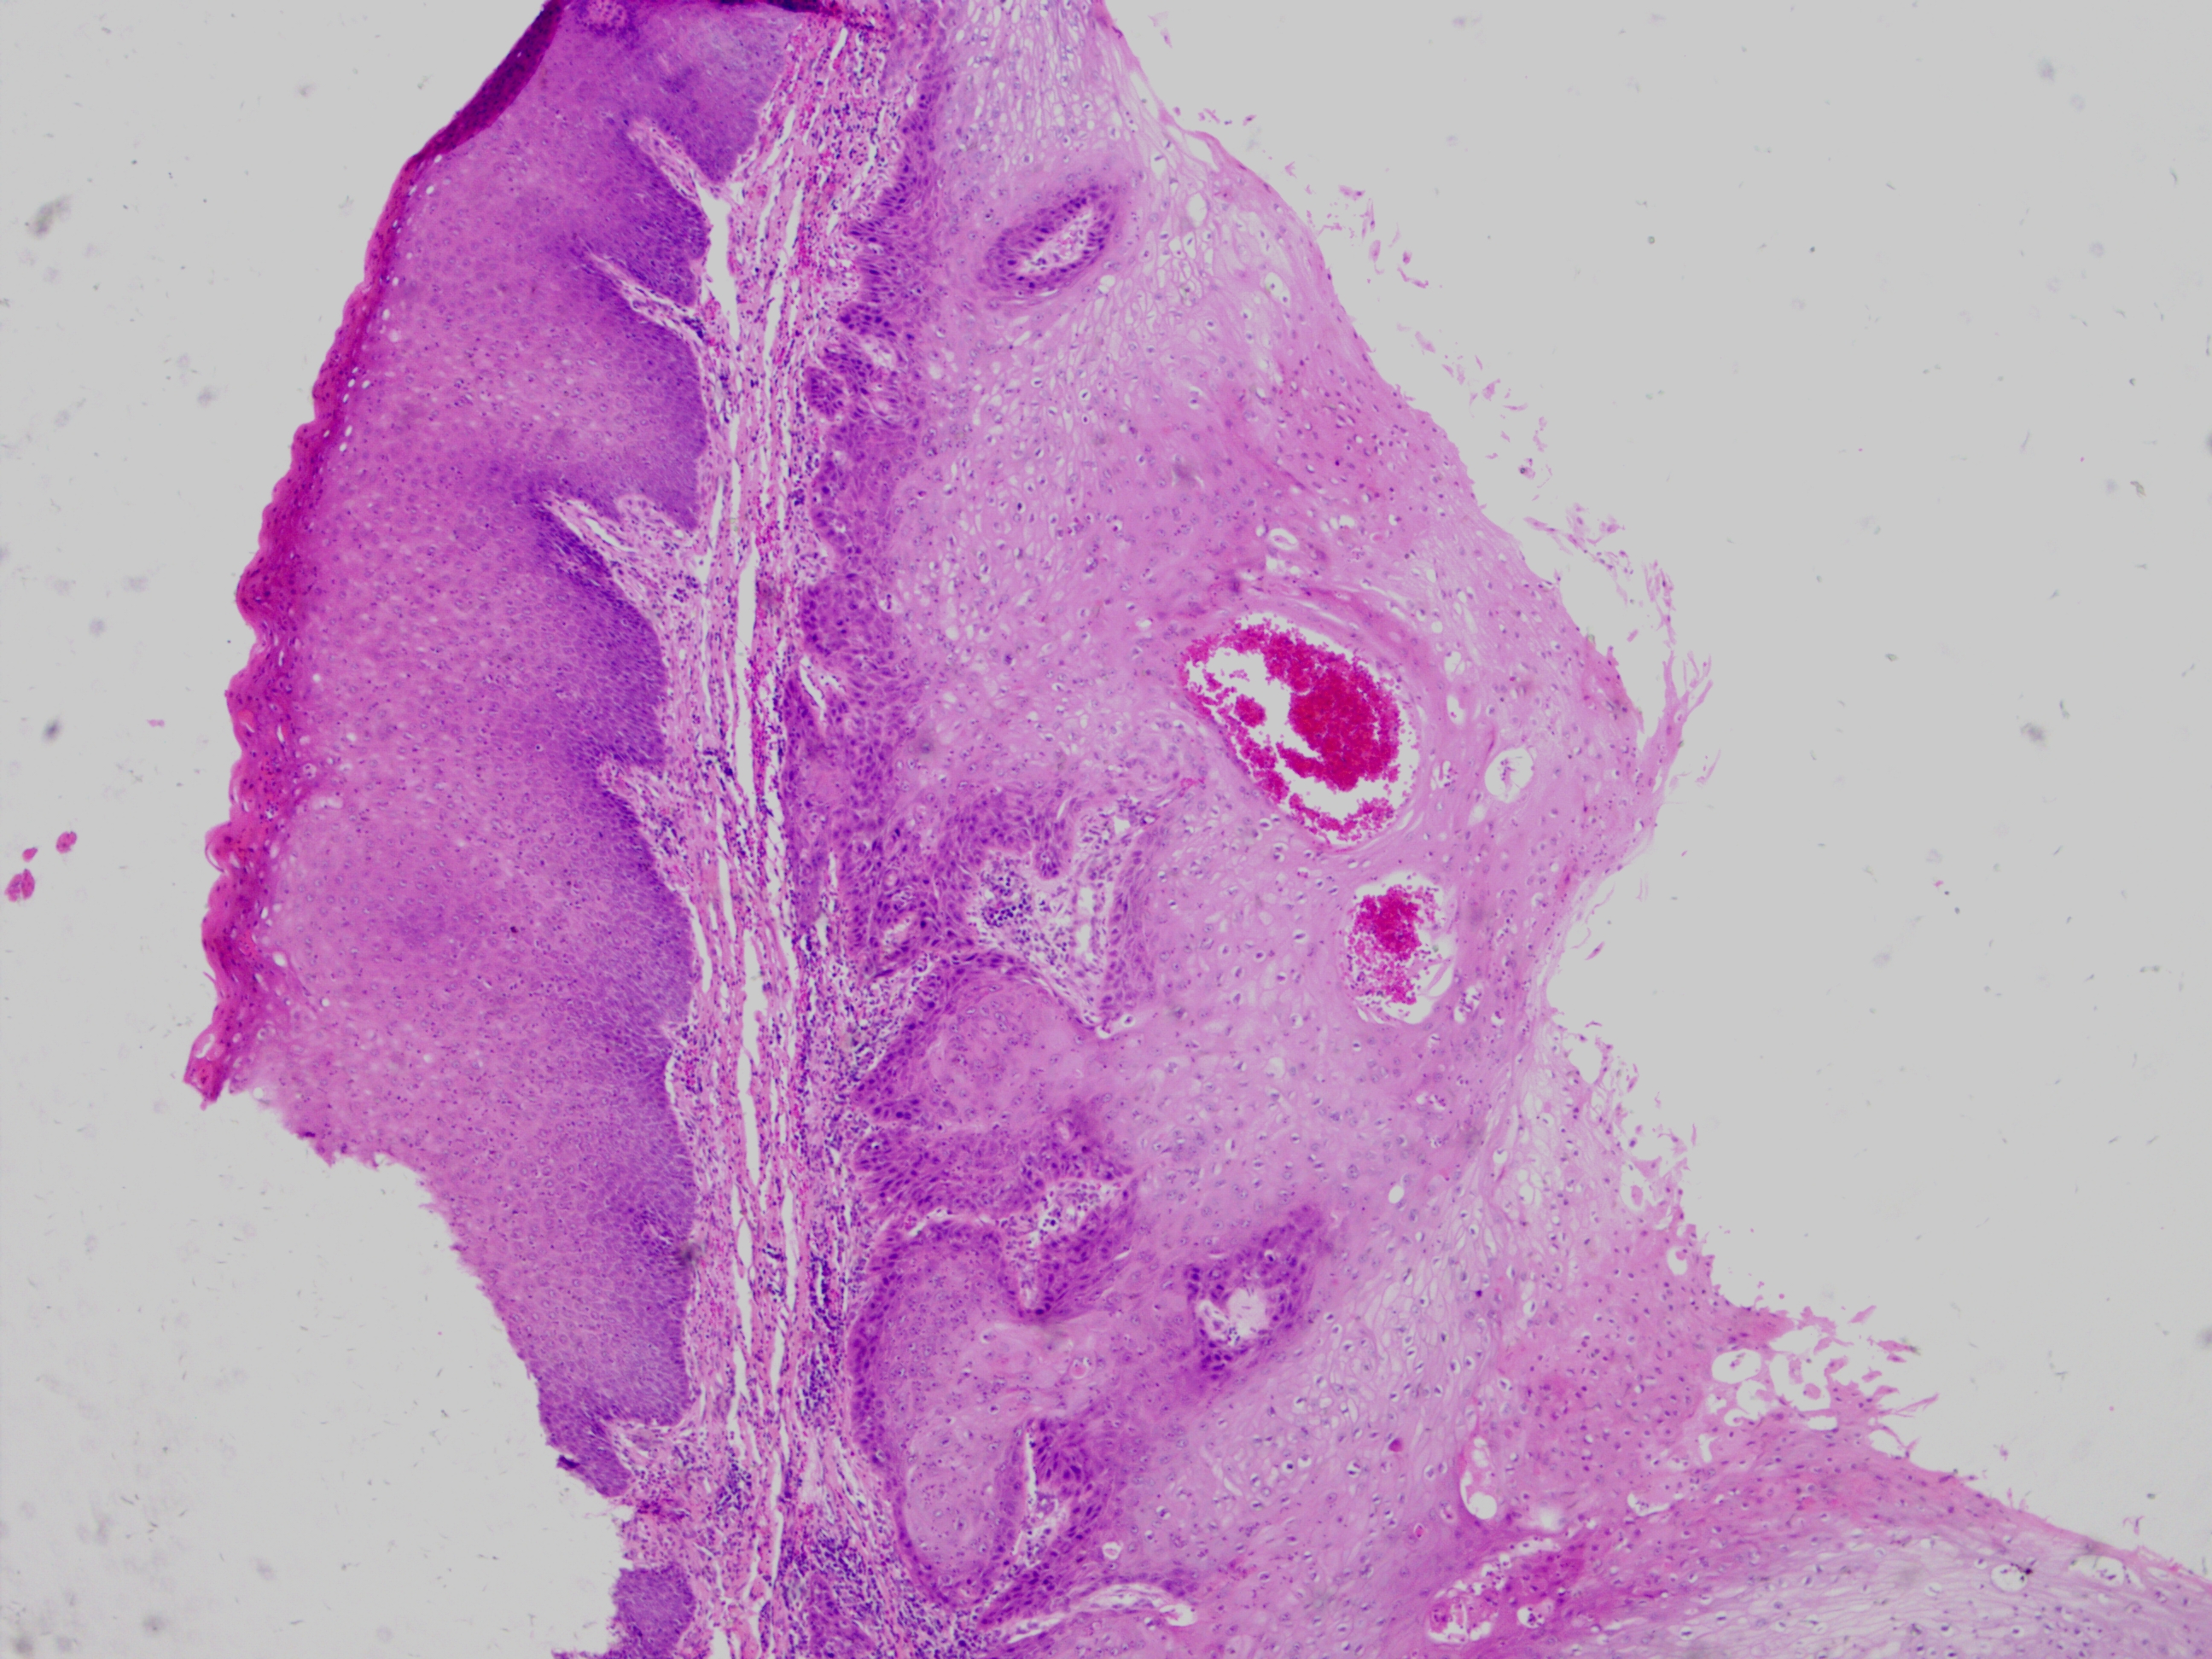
Figure 1. H&E, total magnification 40×.
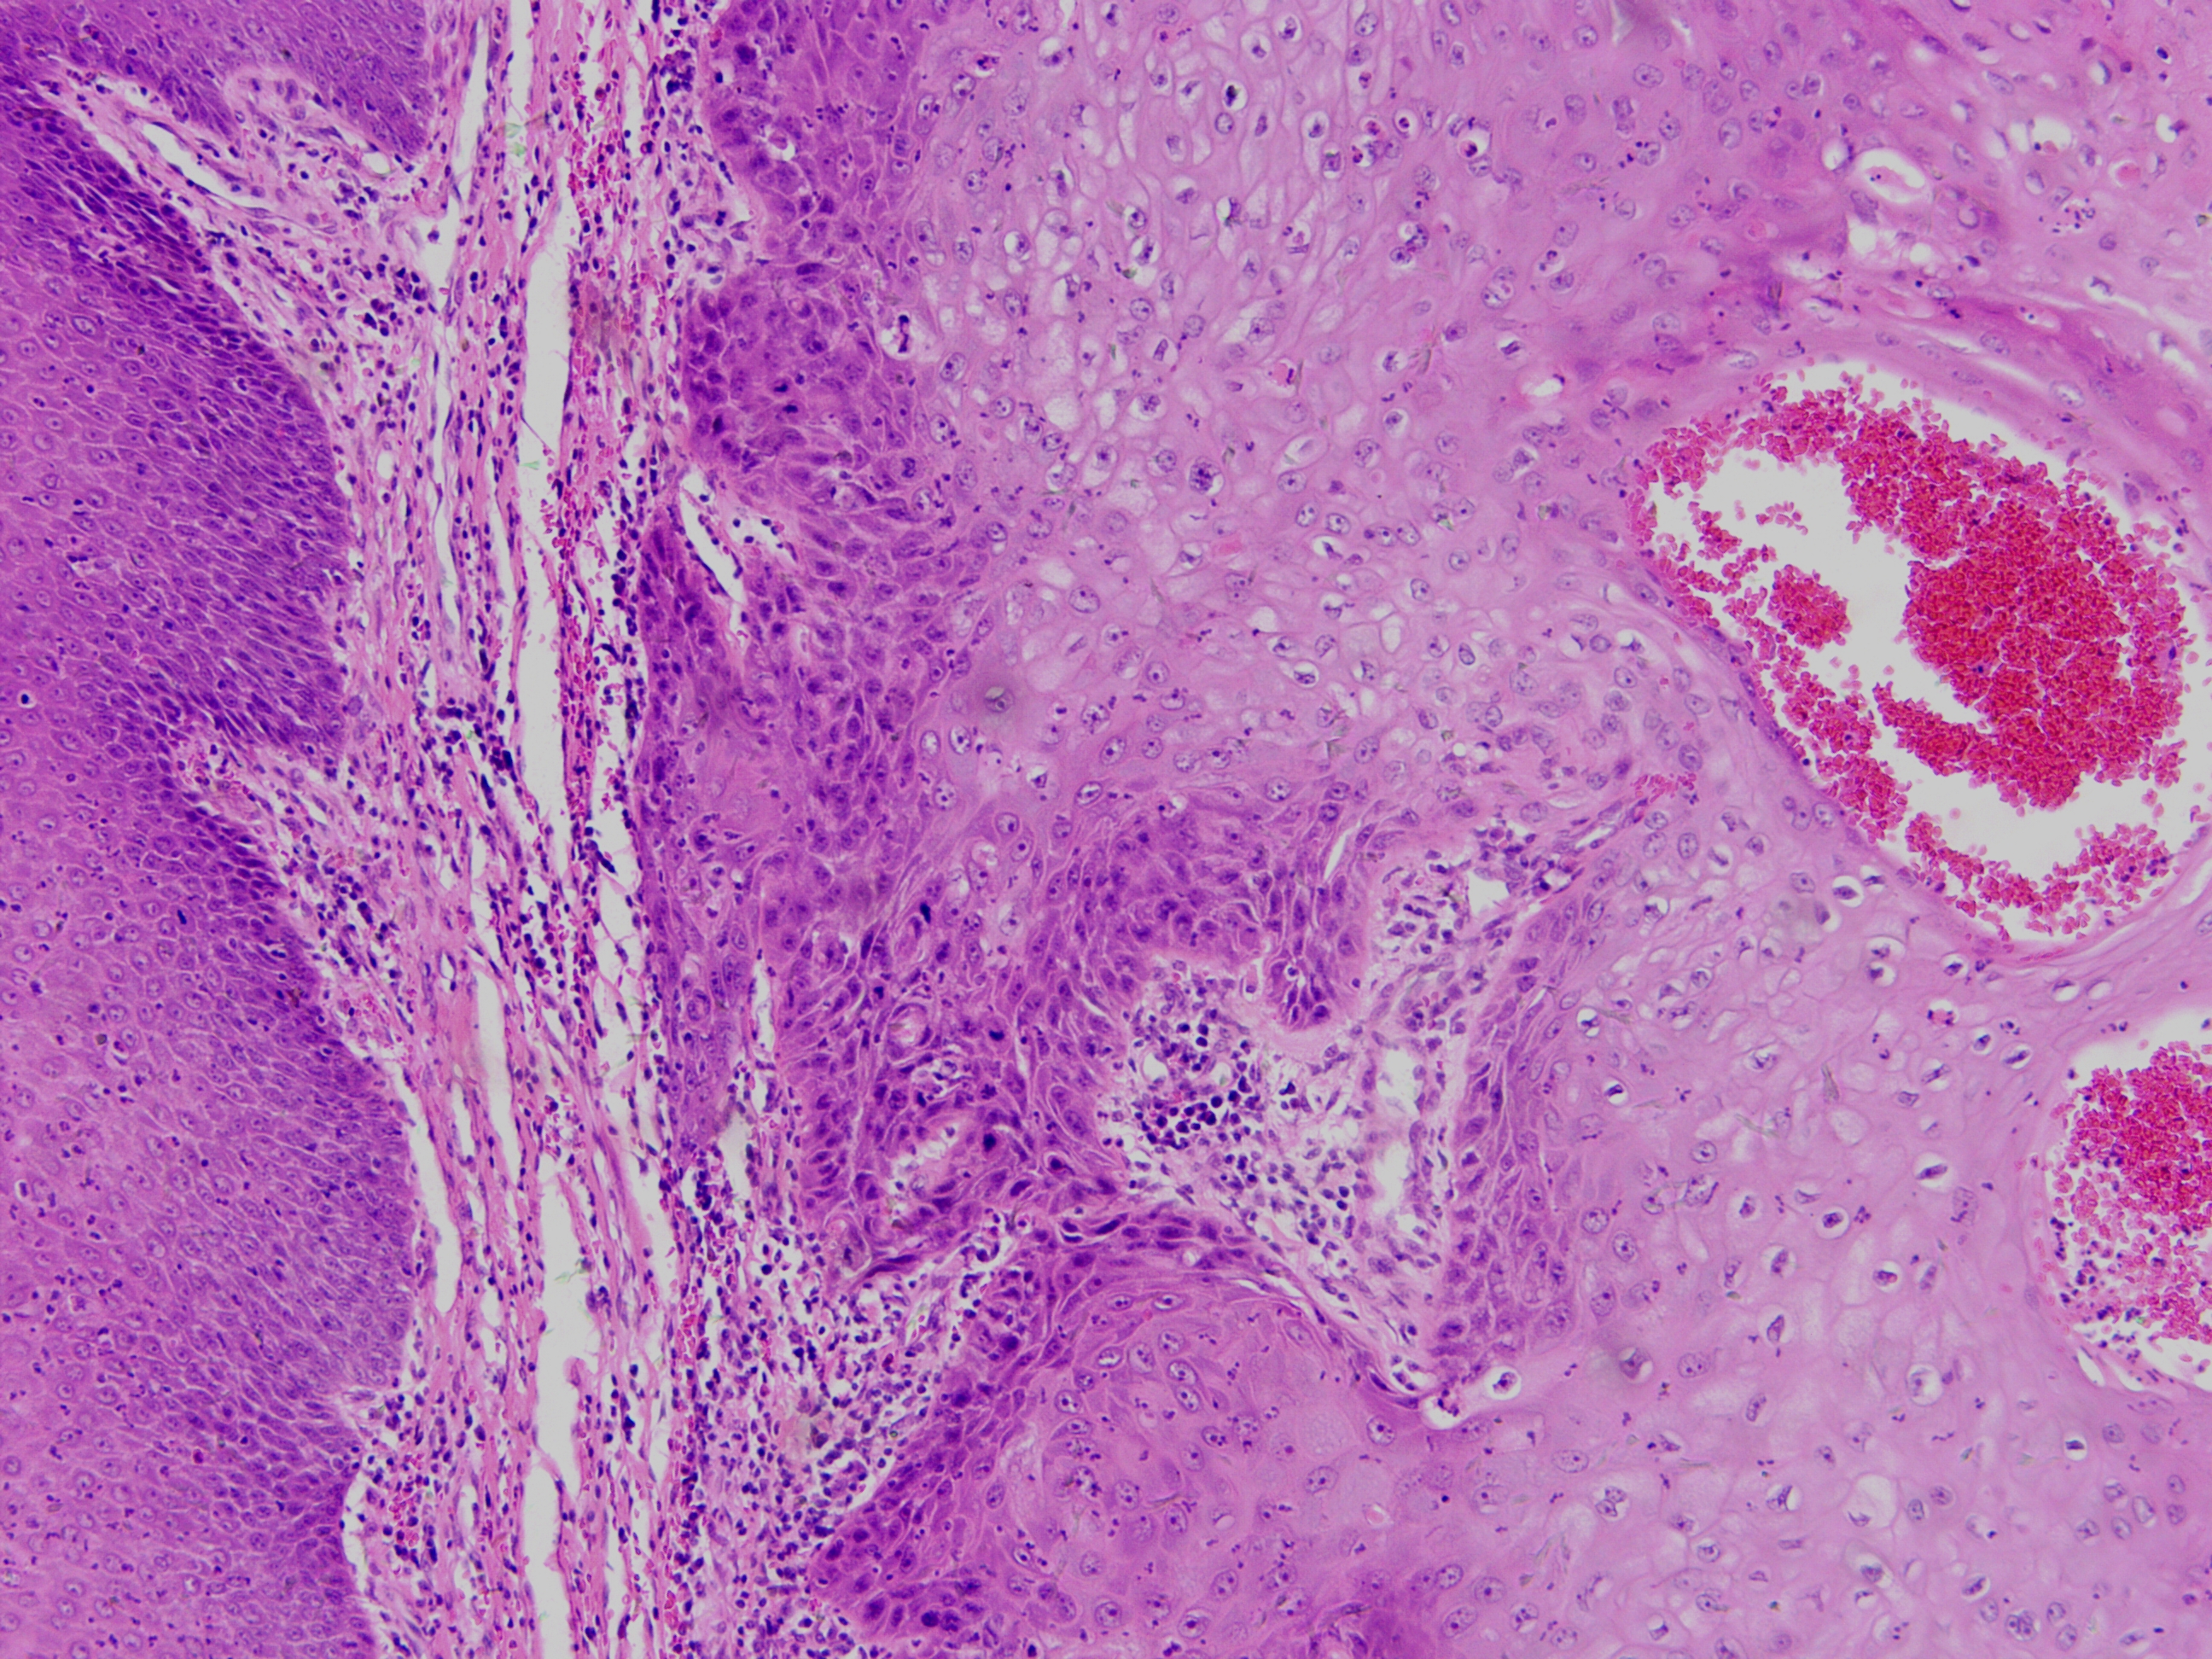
Figure 2. H&E, total magnification 100×.
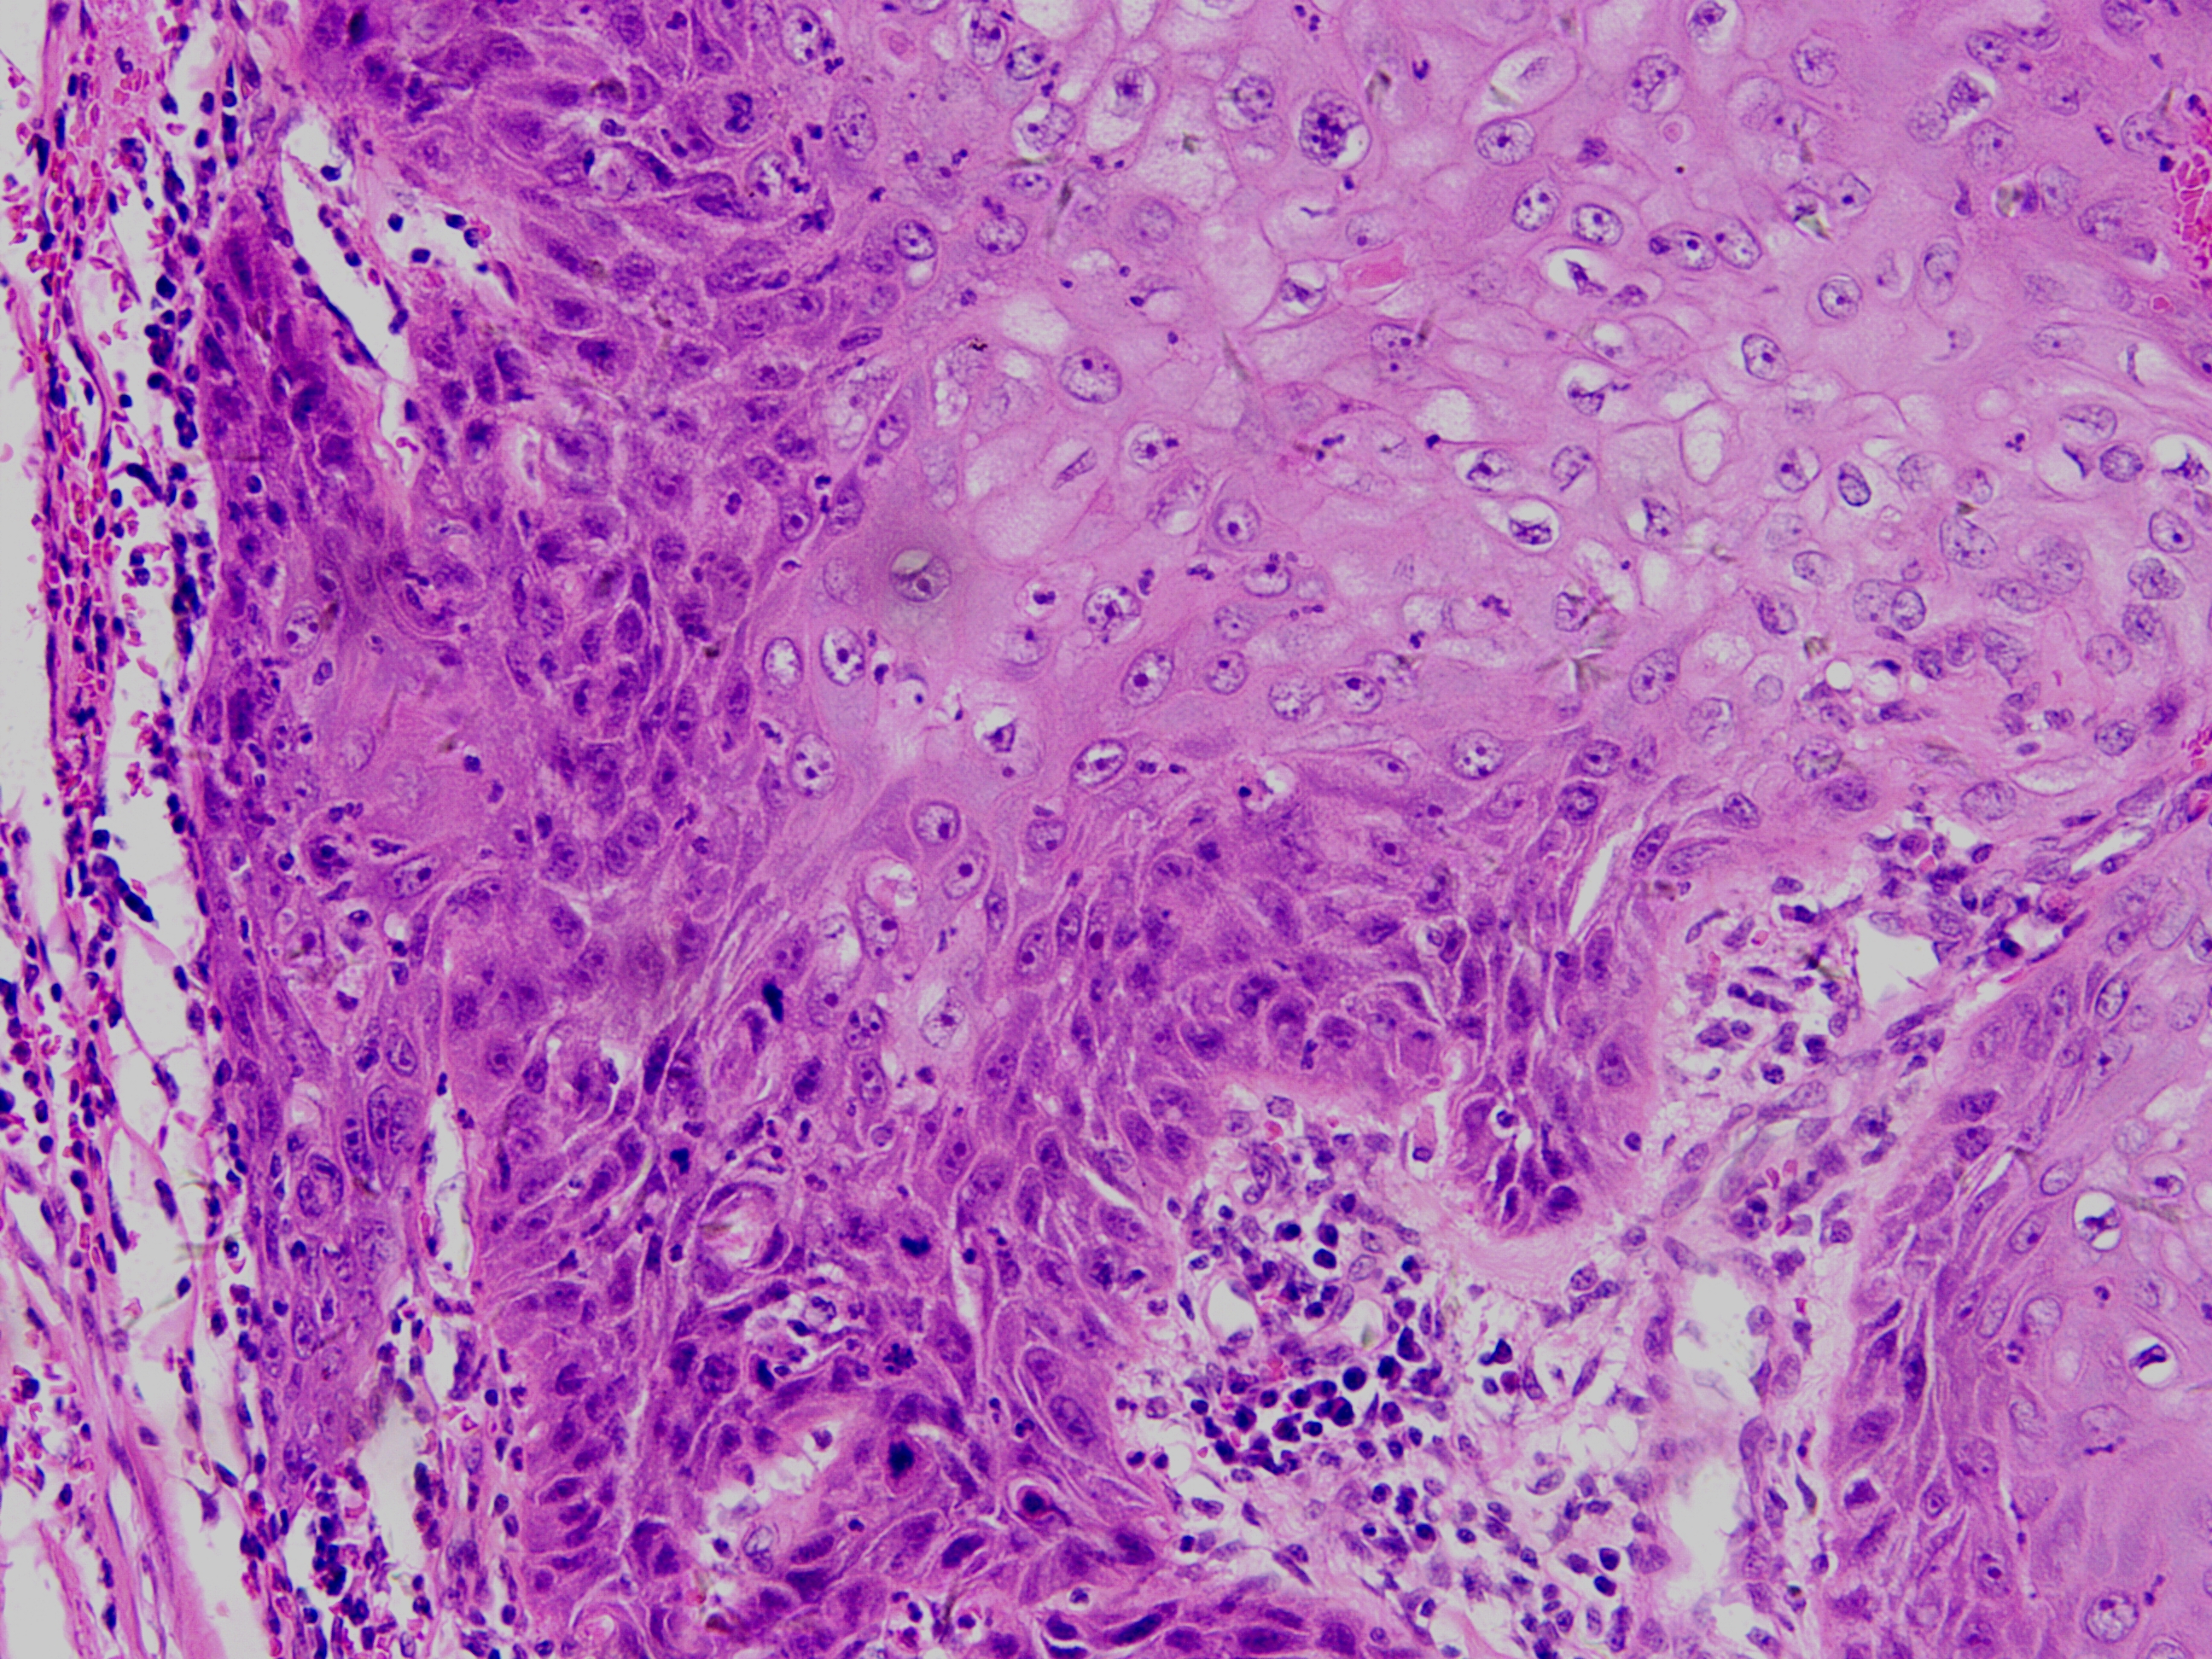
Figure 3. H&E, total magnification 200×.
Histology of a lesion of the oropharynx or palate (H&E). The pathologist photographed the tumor.
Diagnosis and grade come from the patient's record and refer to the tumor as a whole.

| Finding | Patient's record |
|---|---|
| Diagnosis | squamous cell carcinoma |
| Tumor differentiation | moderately differentiated |